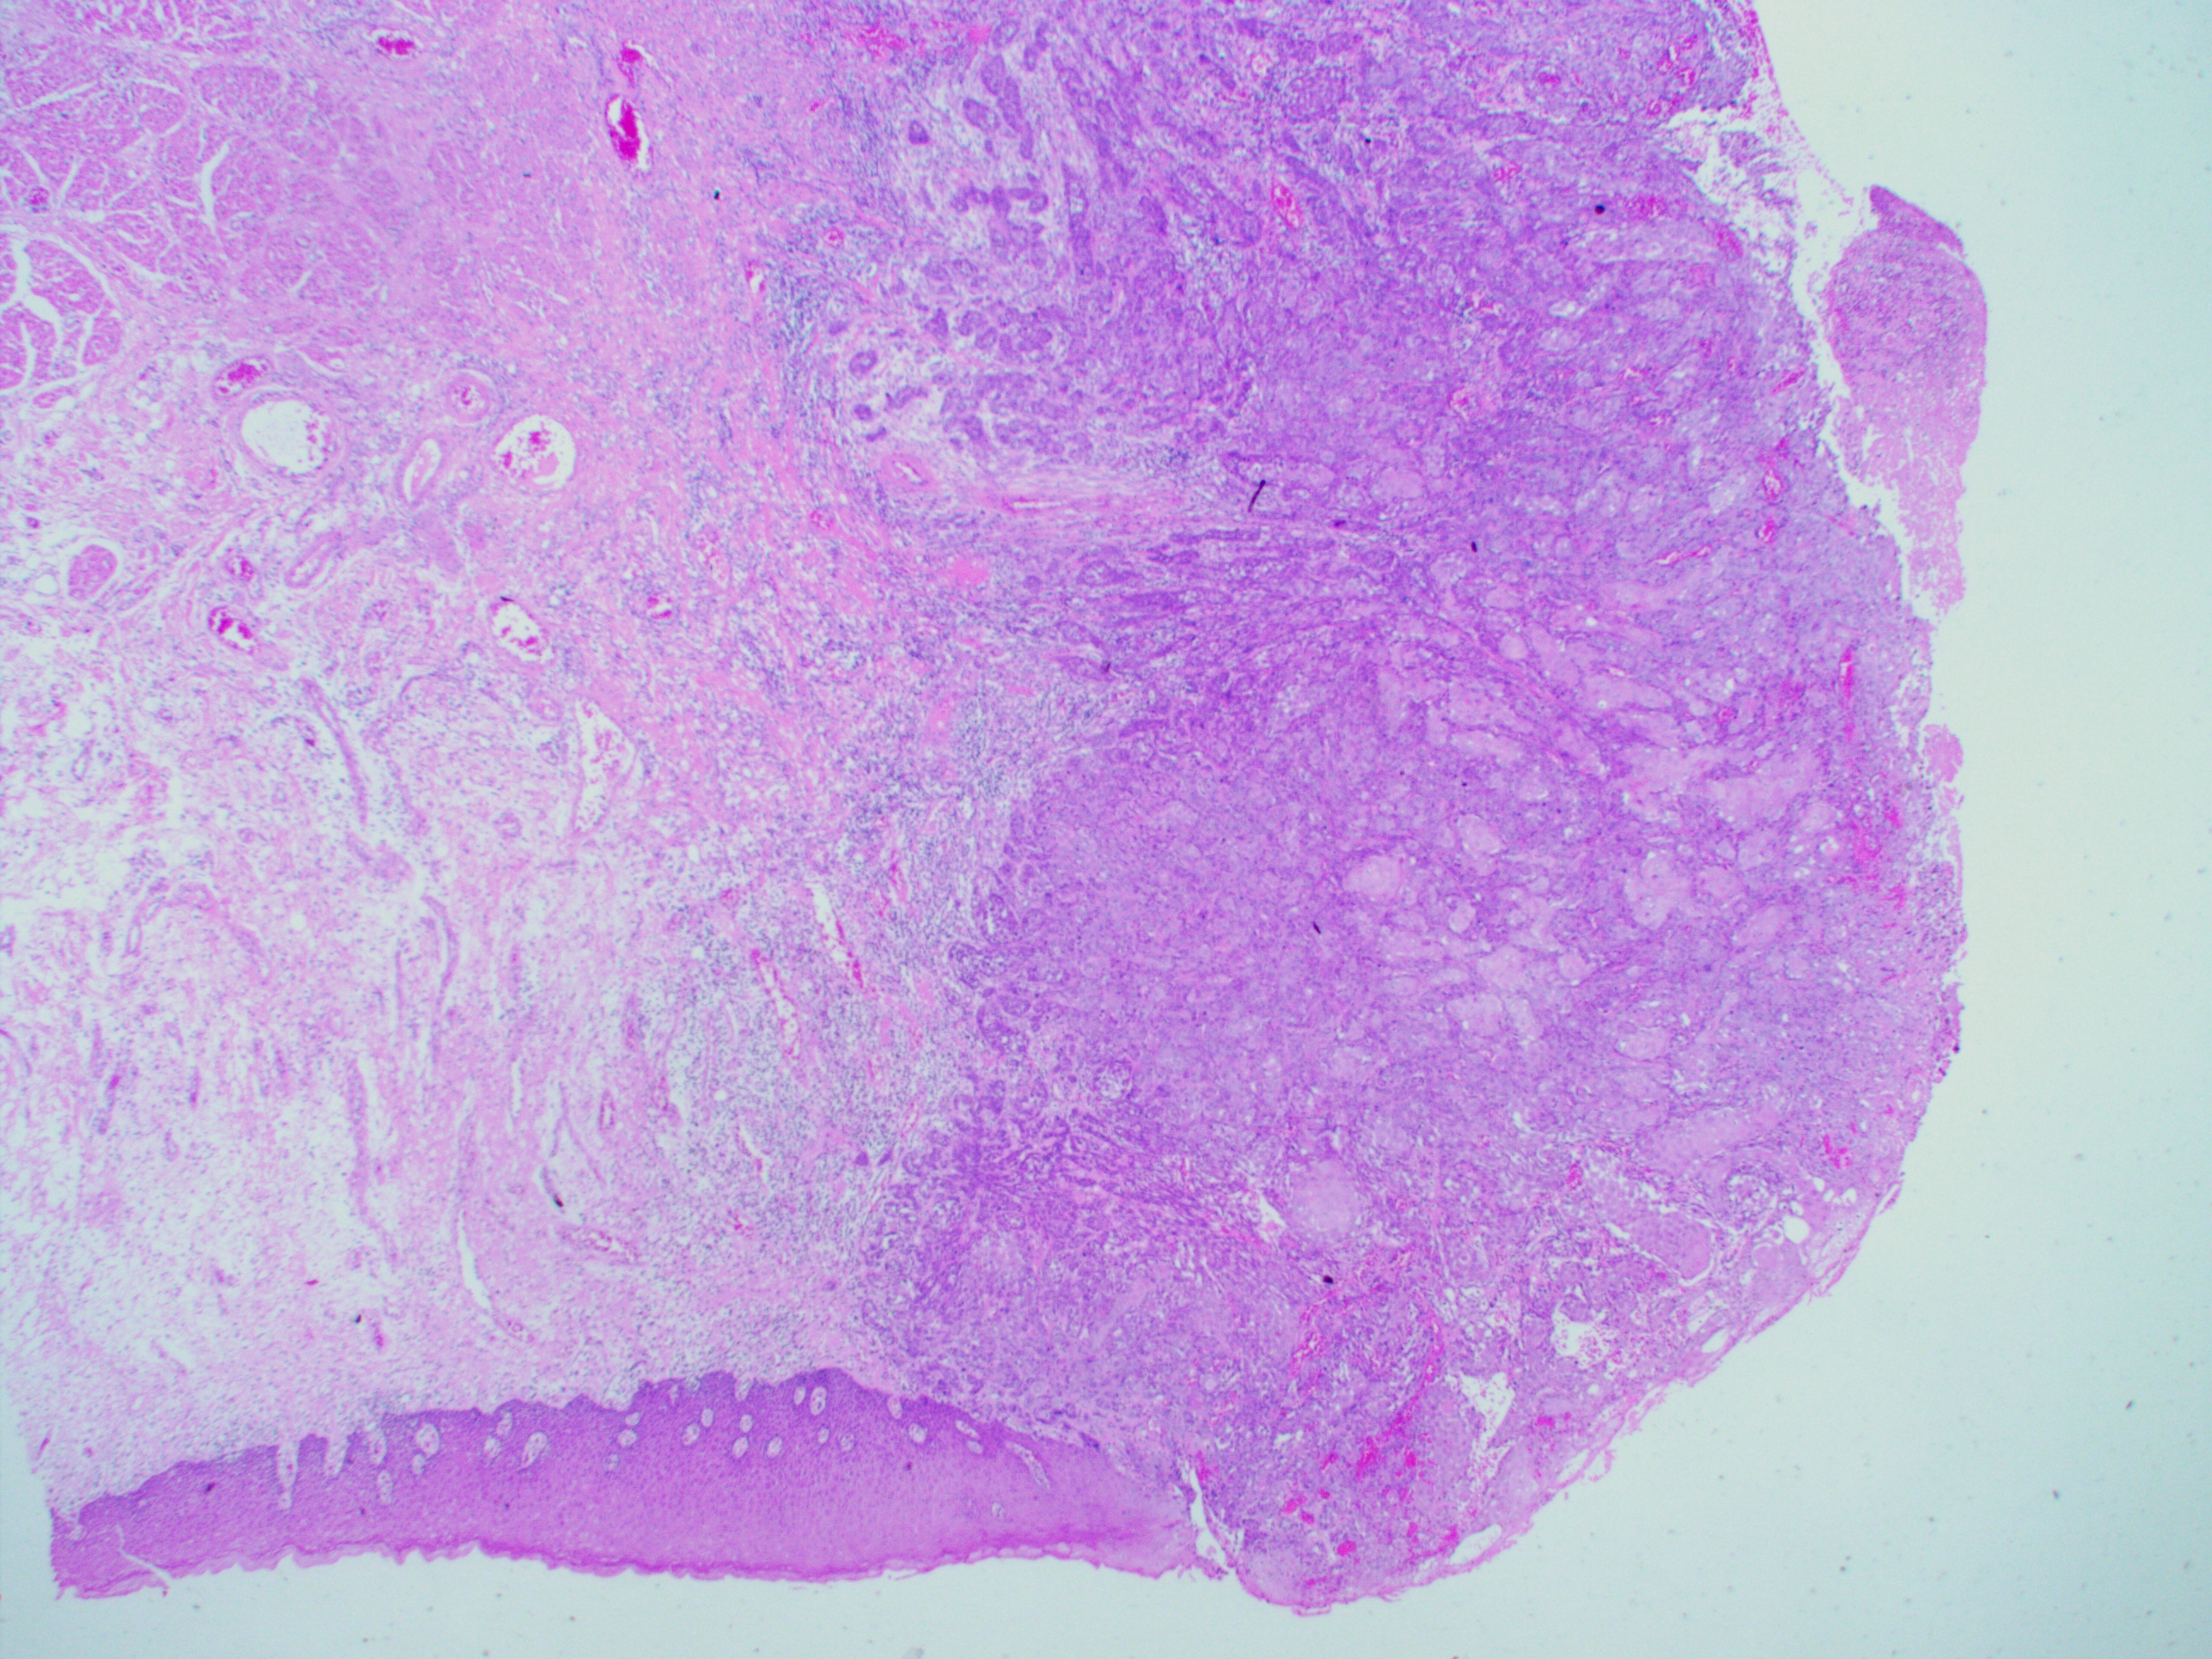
Above: original magnification x20.
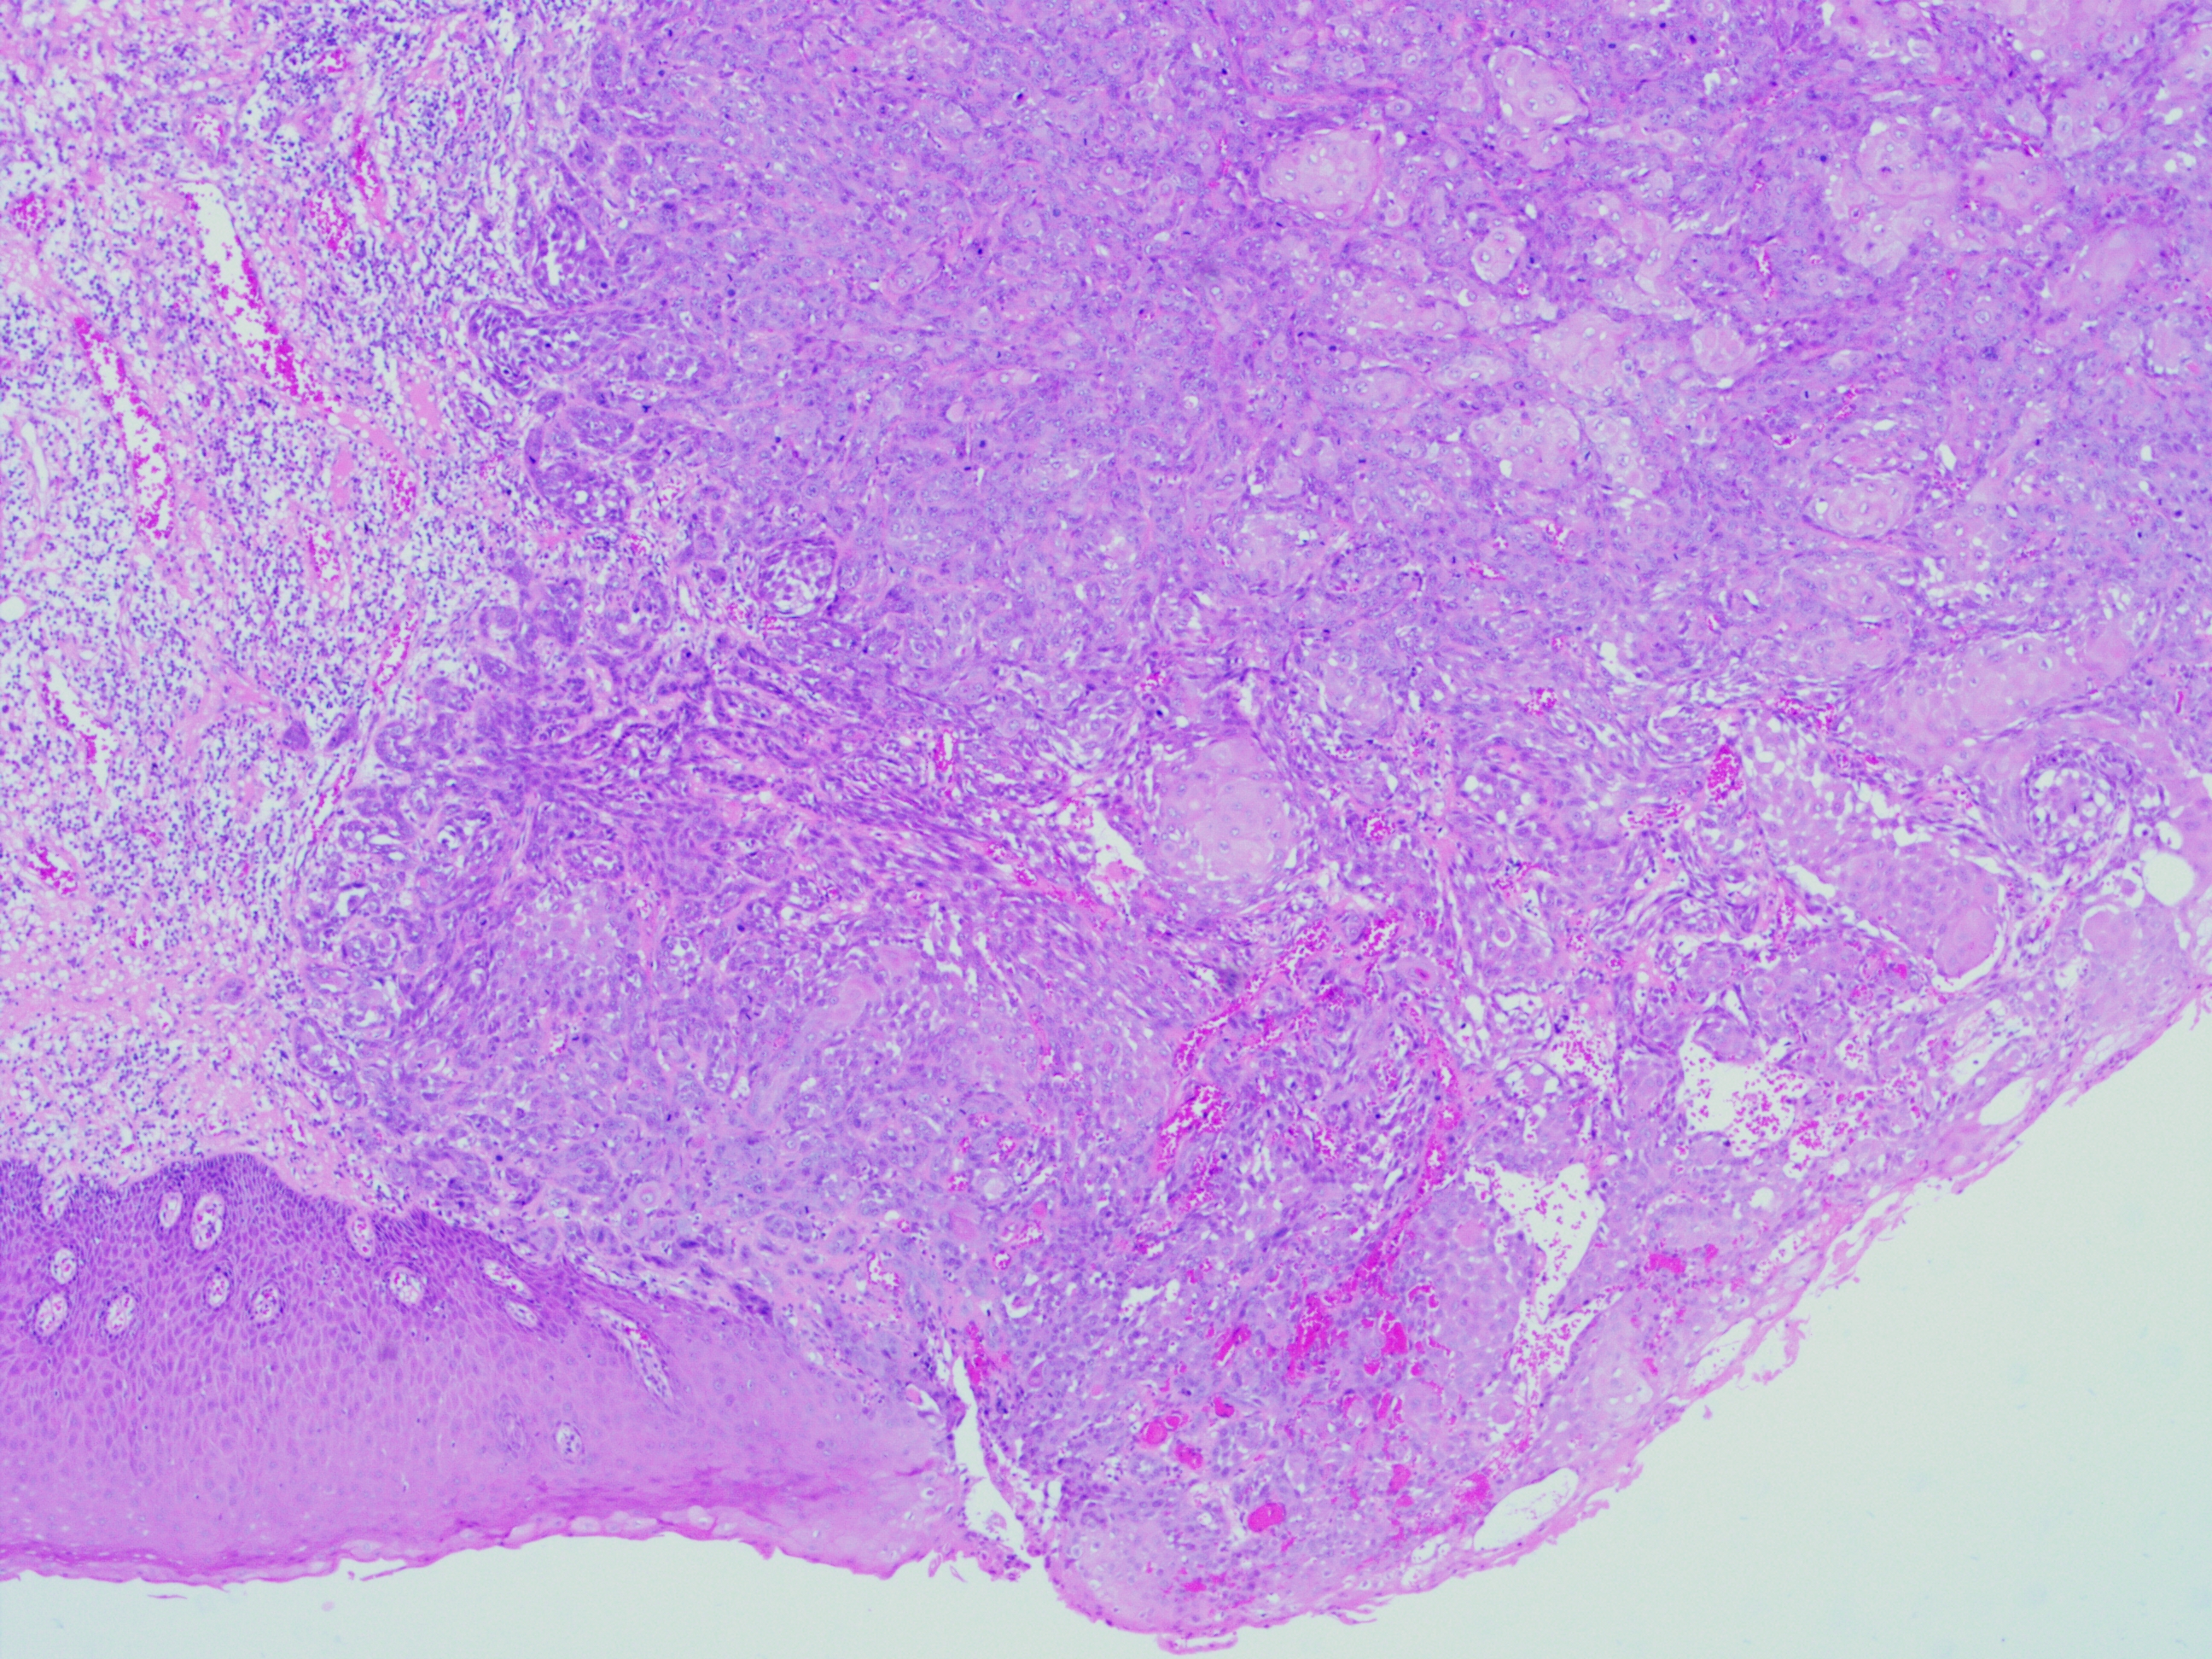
Above: original magnification x40.
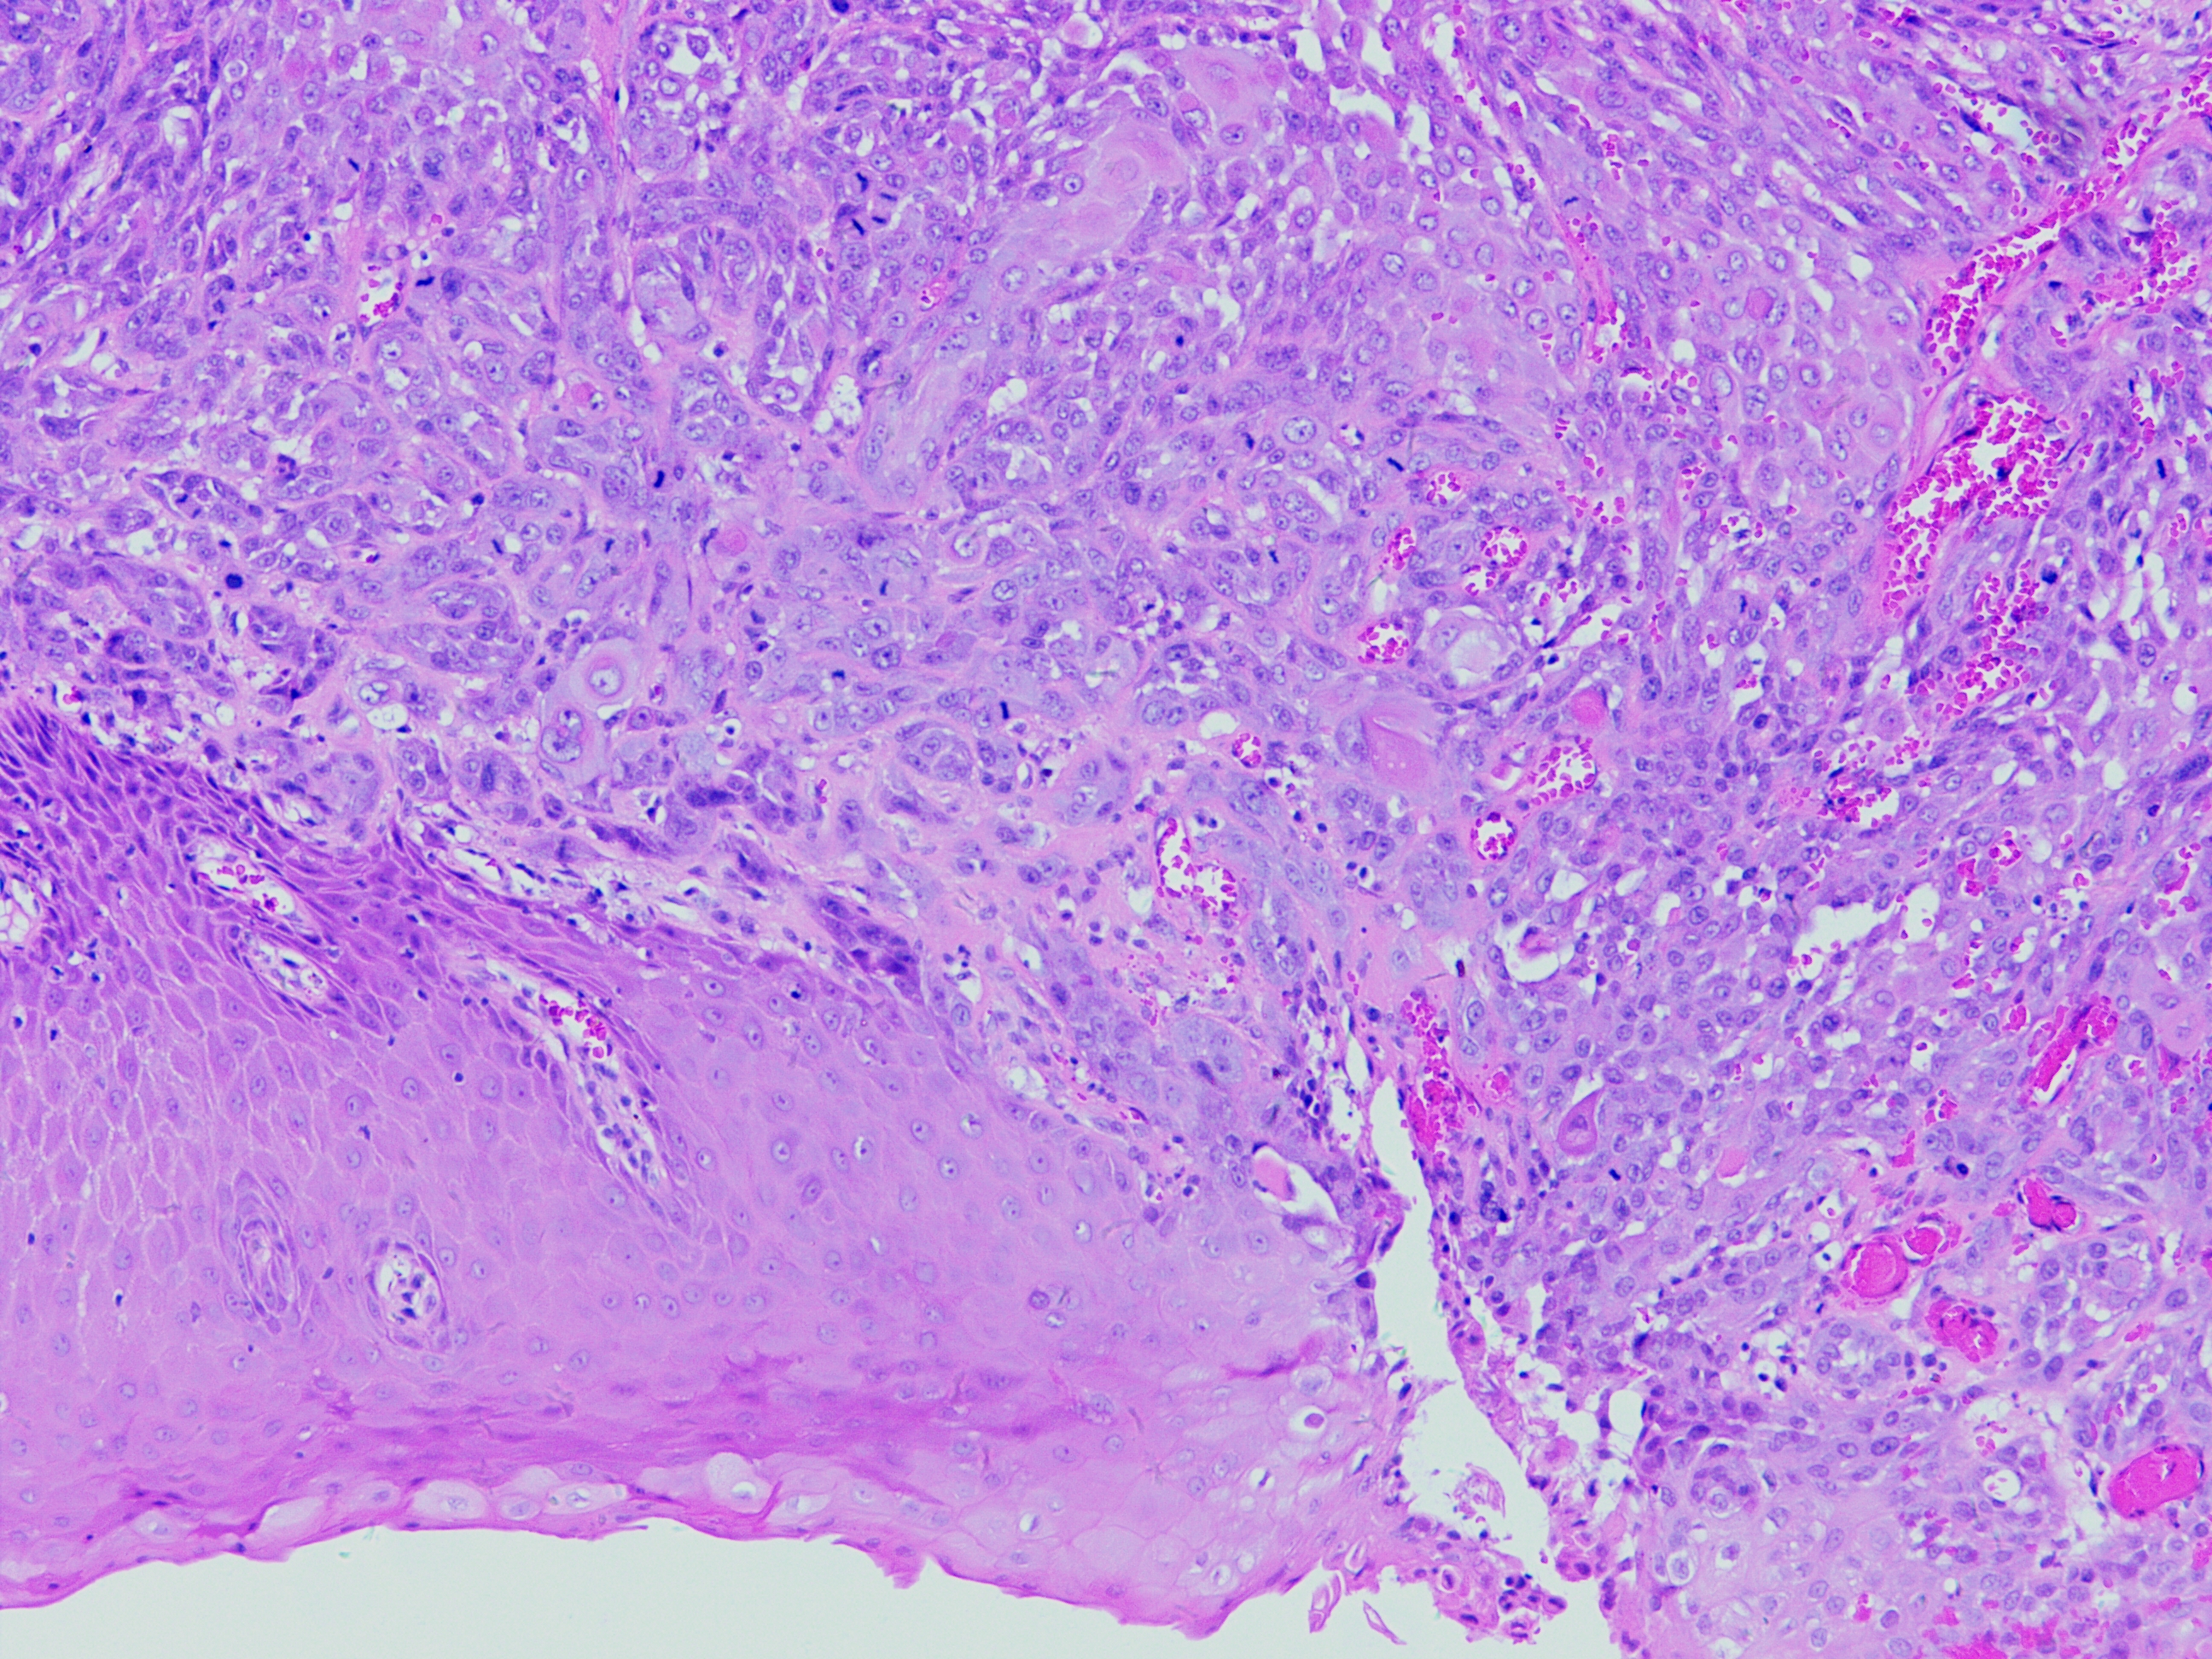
Above: original magnification x100.
Histology of a lesion of the inner cheek (H&E). The pathologist photographed the lesion.
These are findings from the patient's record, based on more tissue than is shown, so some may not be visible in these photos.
The recorded diagnosis is poorly differentiated squamous cell carcinoma of the buccal mucosa. The patient's record lists perineural invasion and regional lymph node metastasis. The record shows no intravascular tumor emboli. The surgical margin was recorded as negative.